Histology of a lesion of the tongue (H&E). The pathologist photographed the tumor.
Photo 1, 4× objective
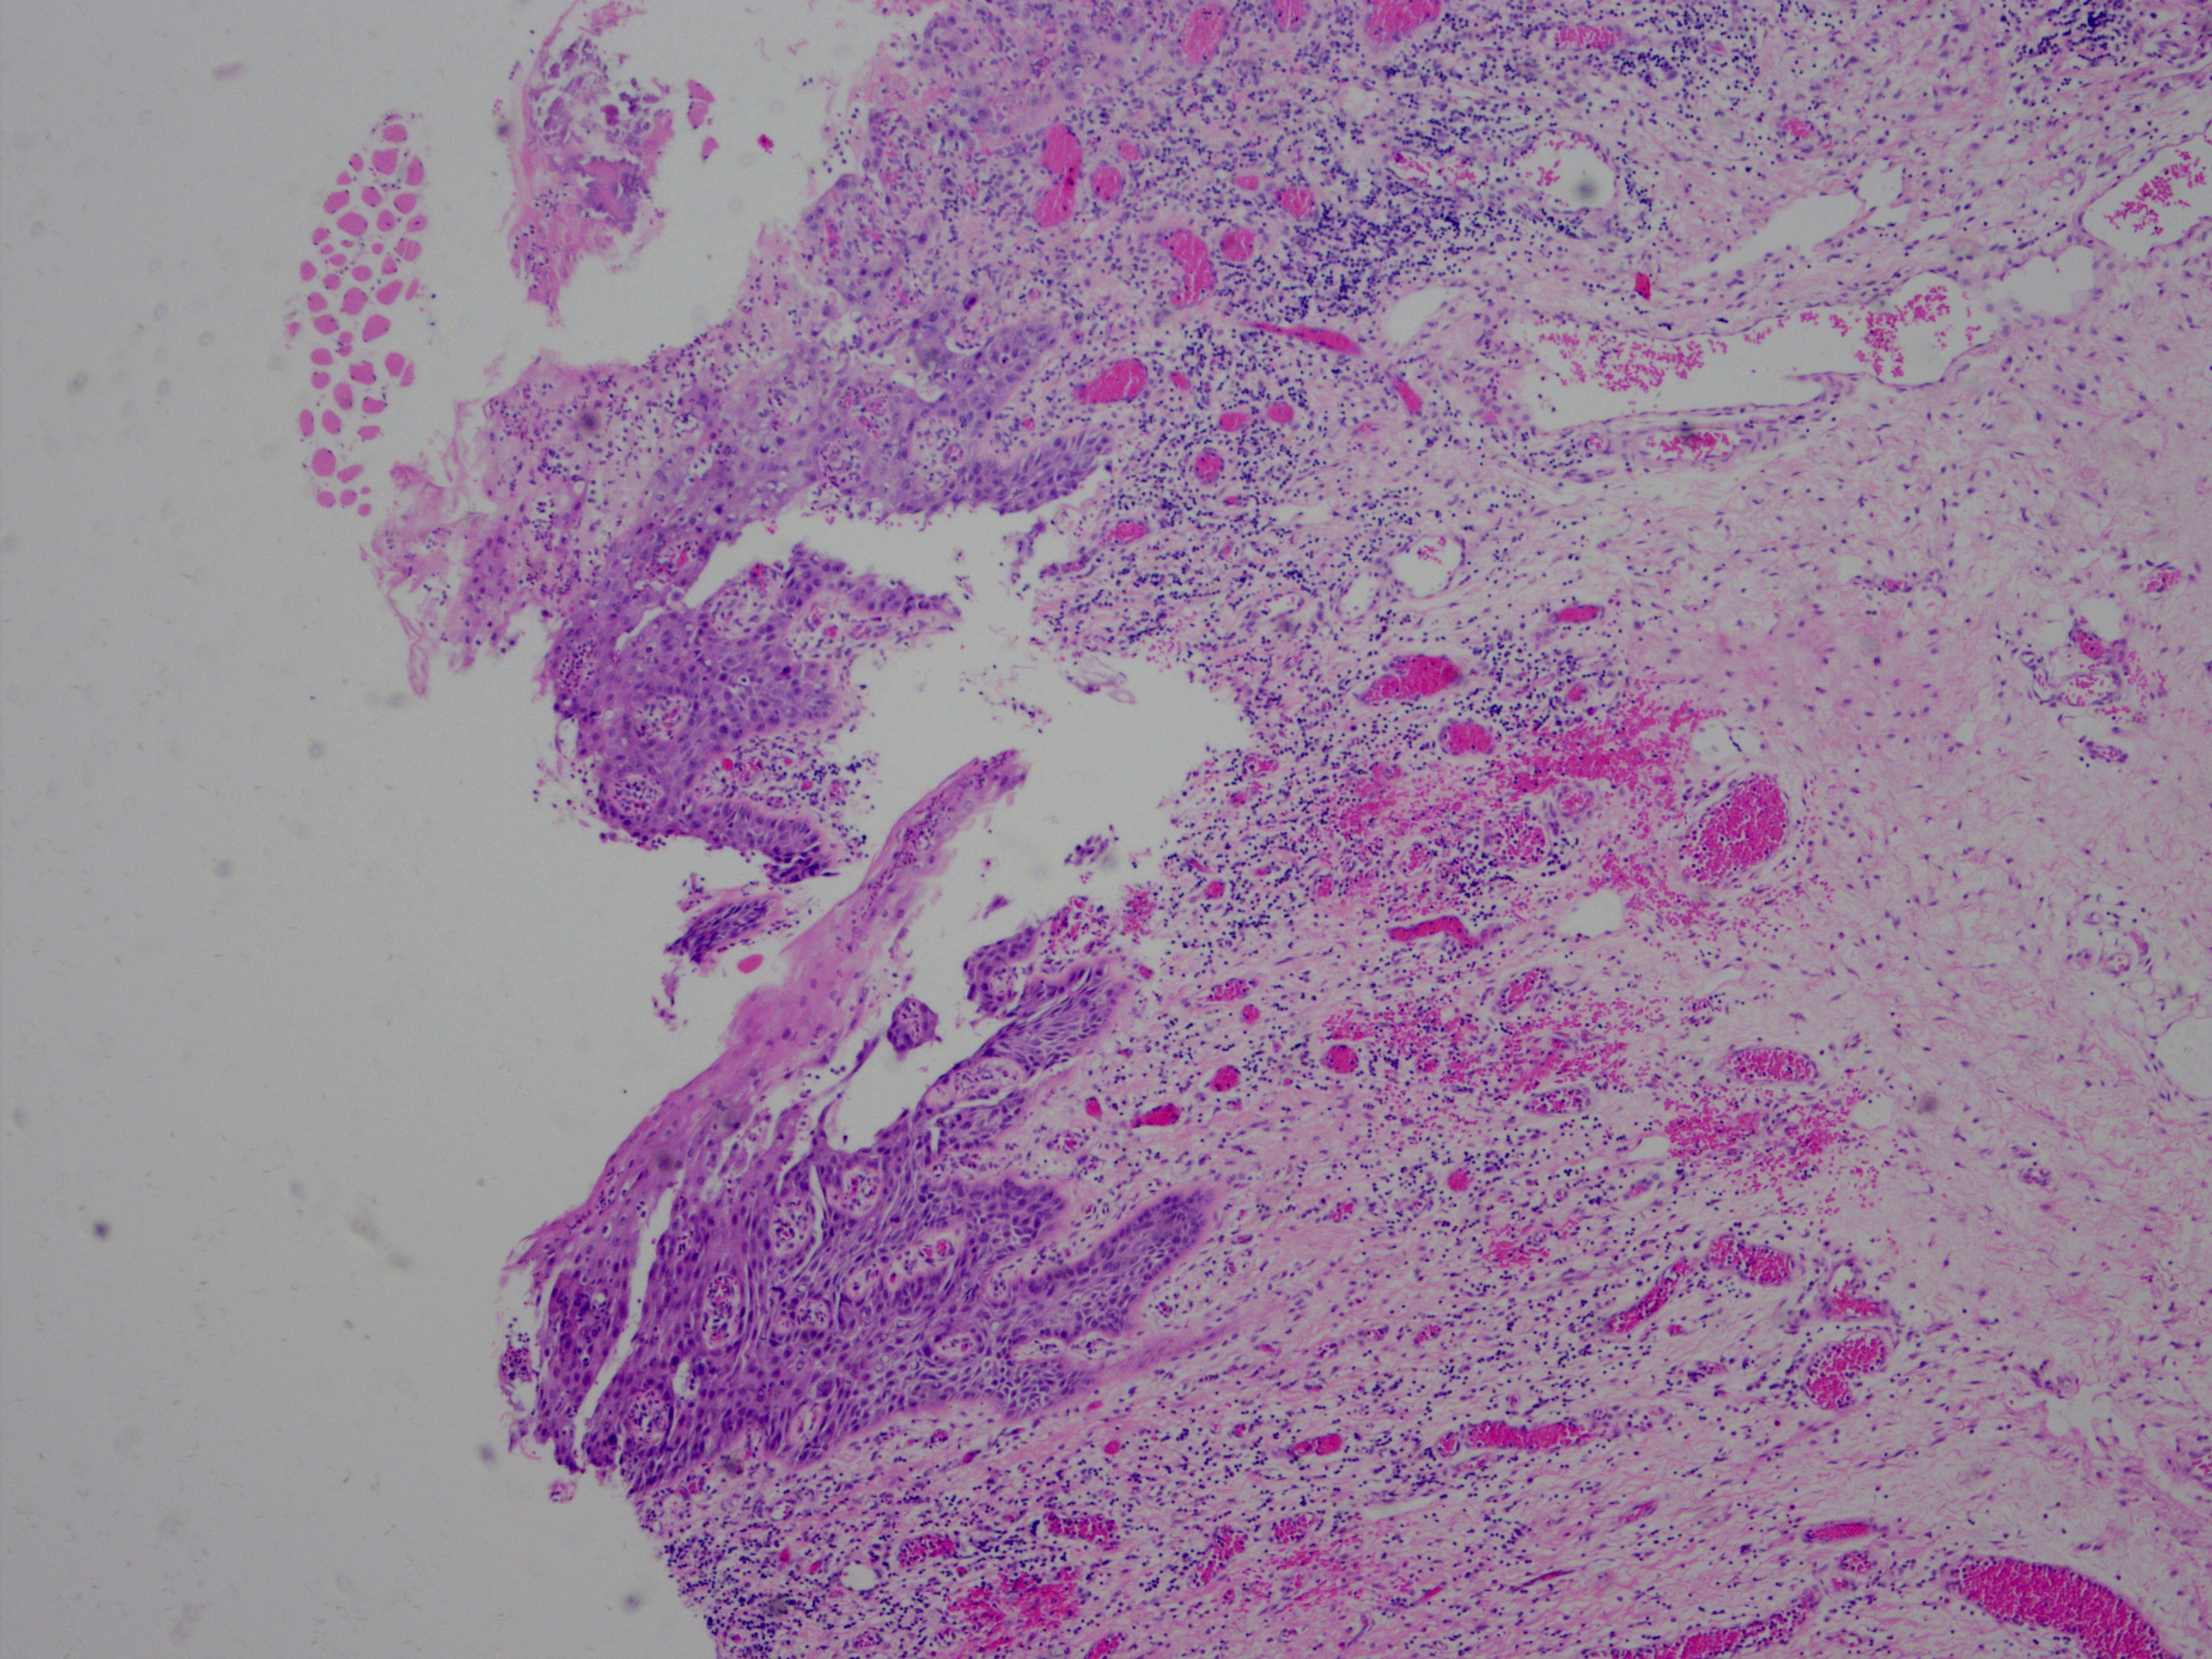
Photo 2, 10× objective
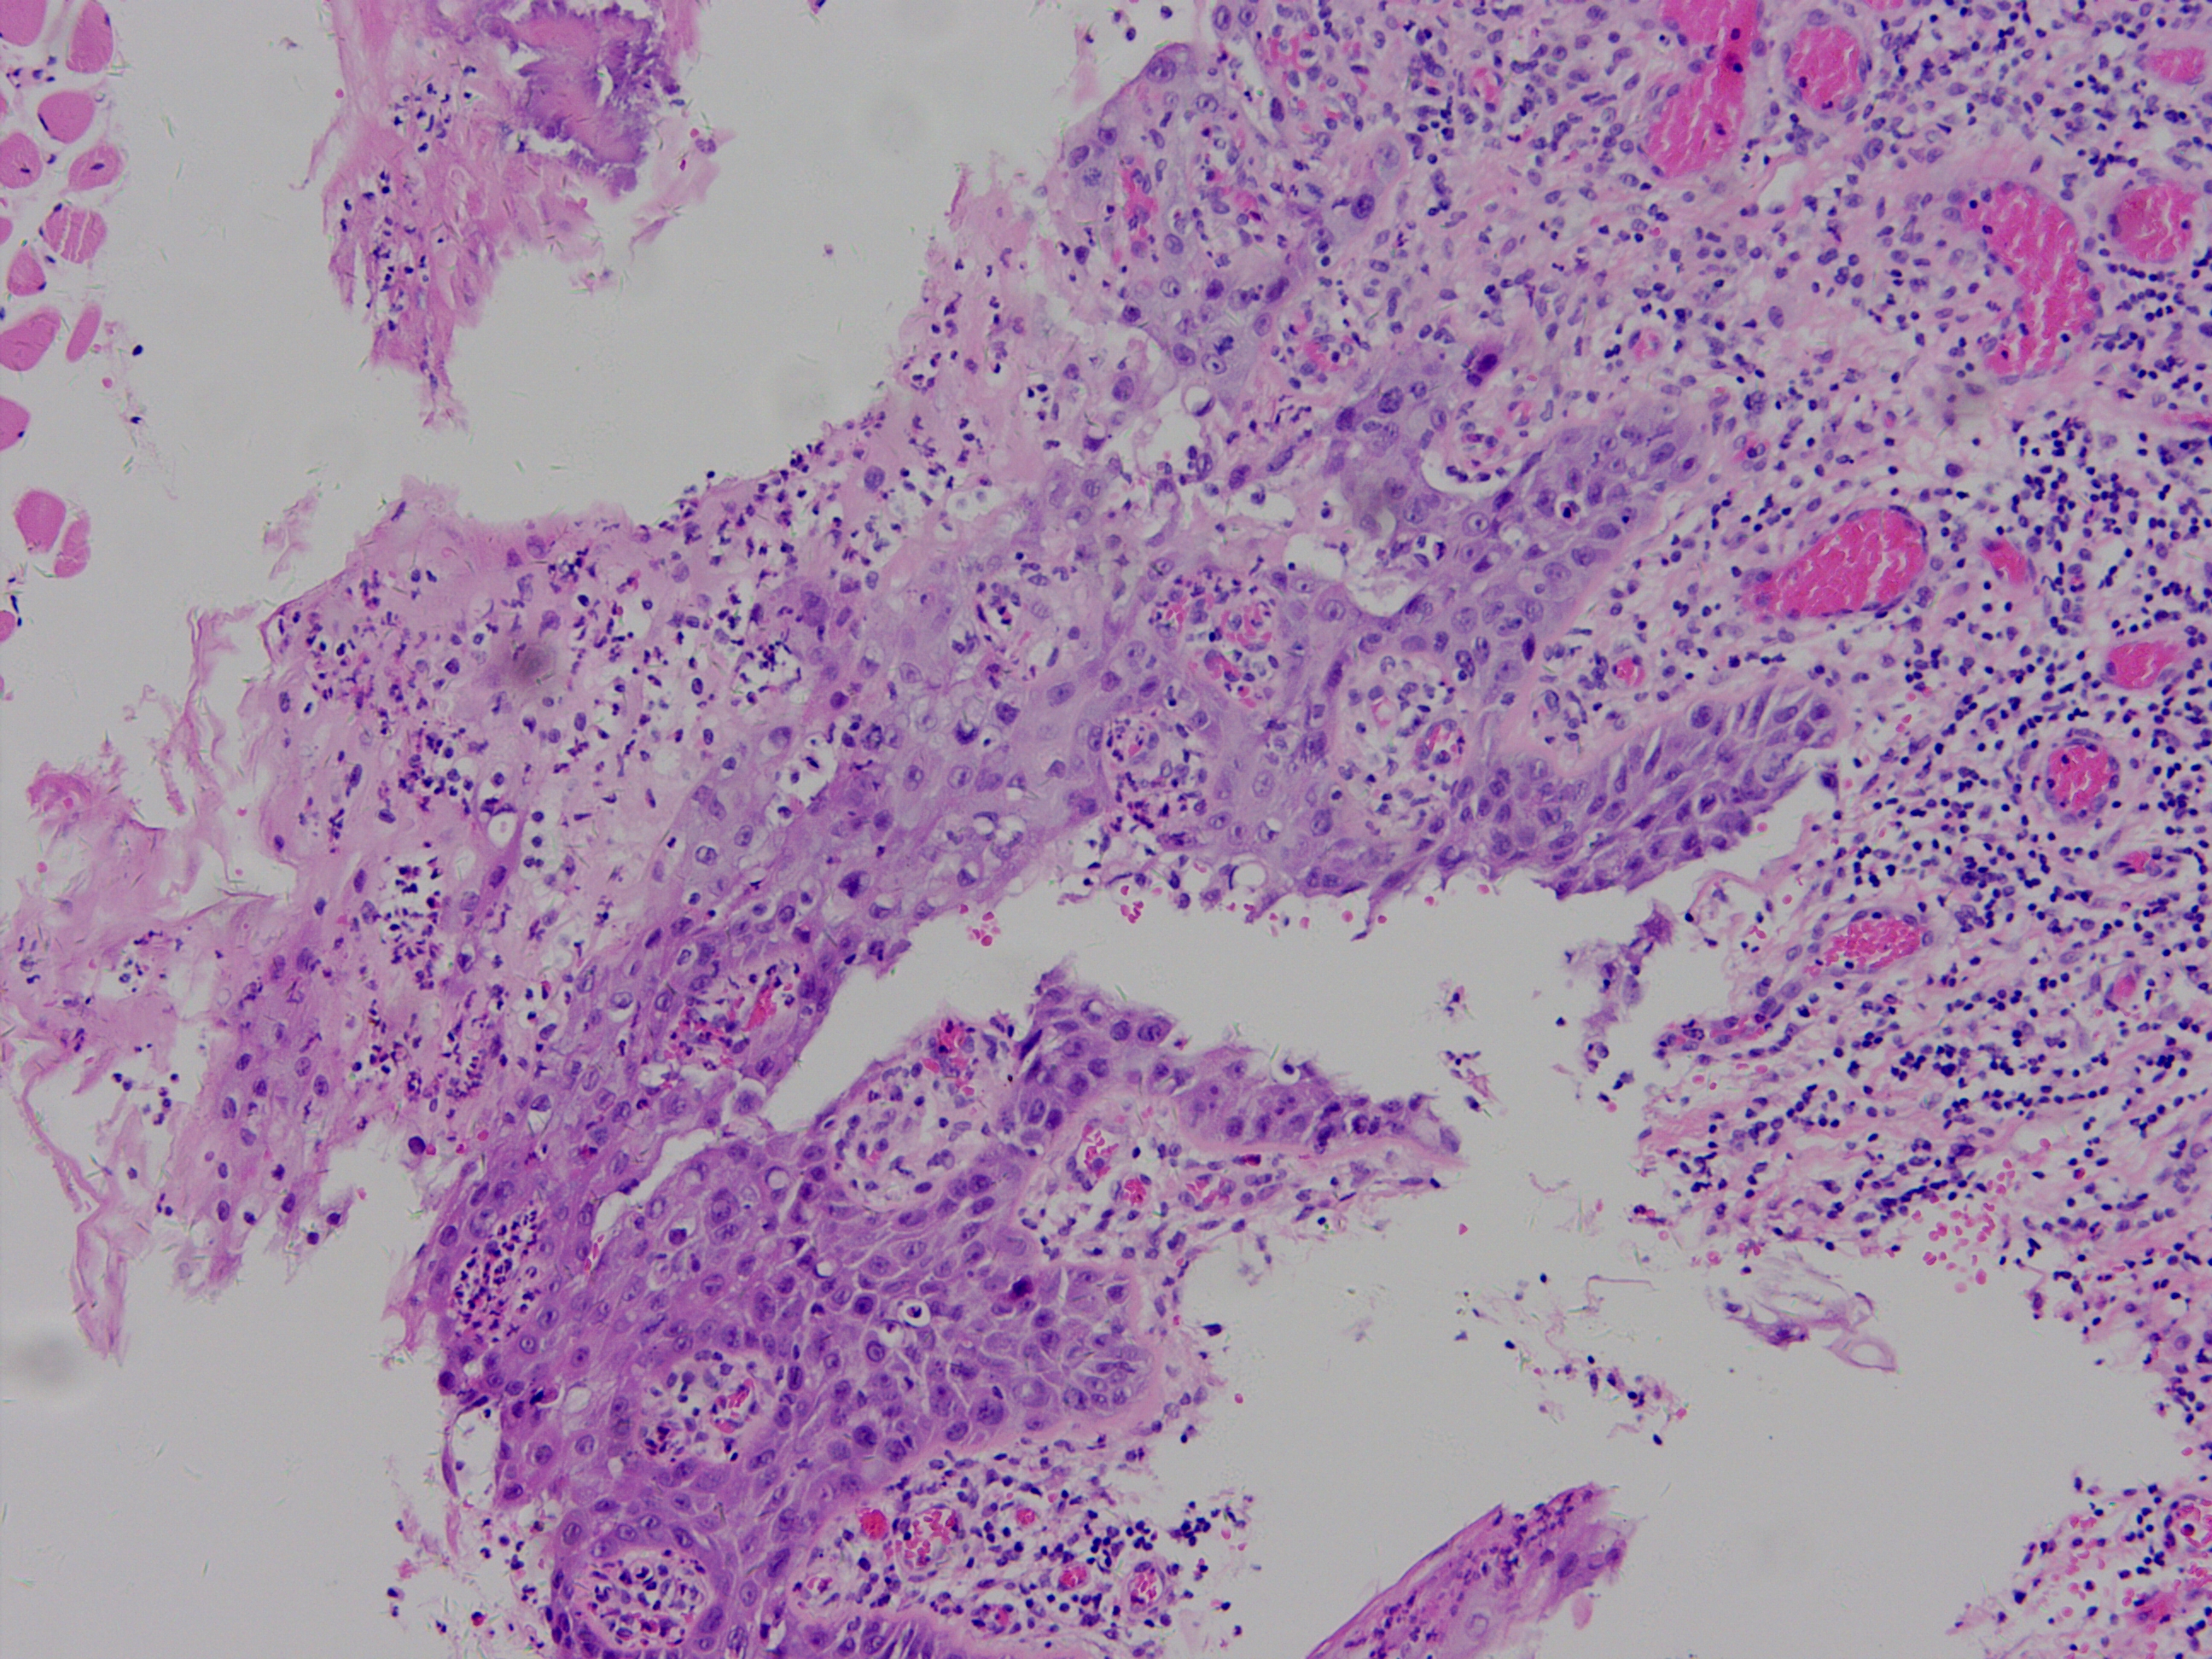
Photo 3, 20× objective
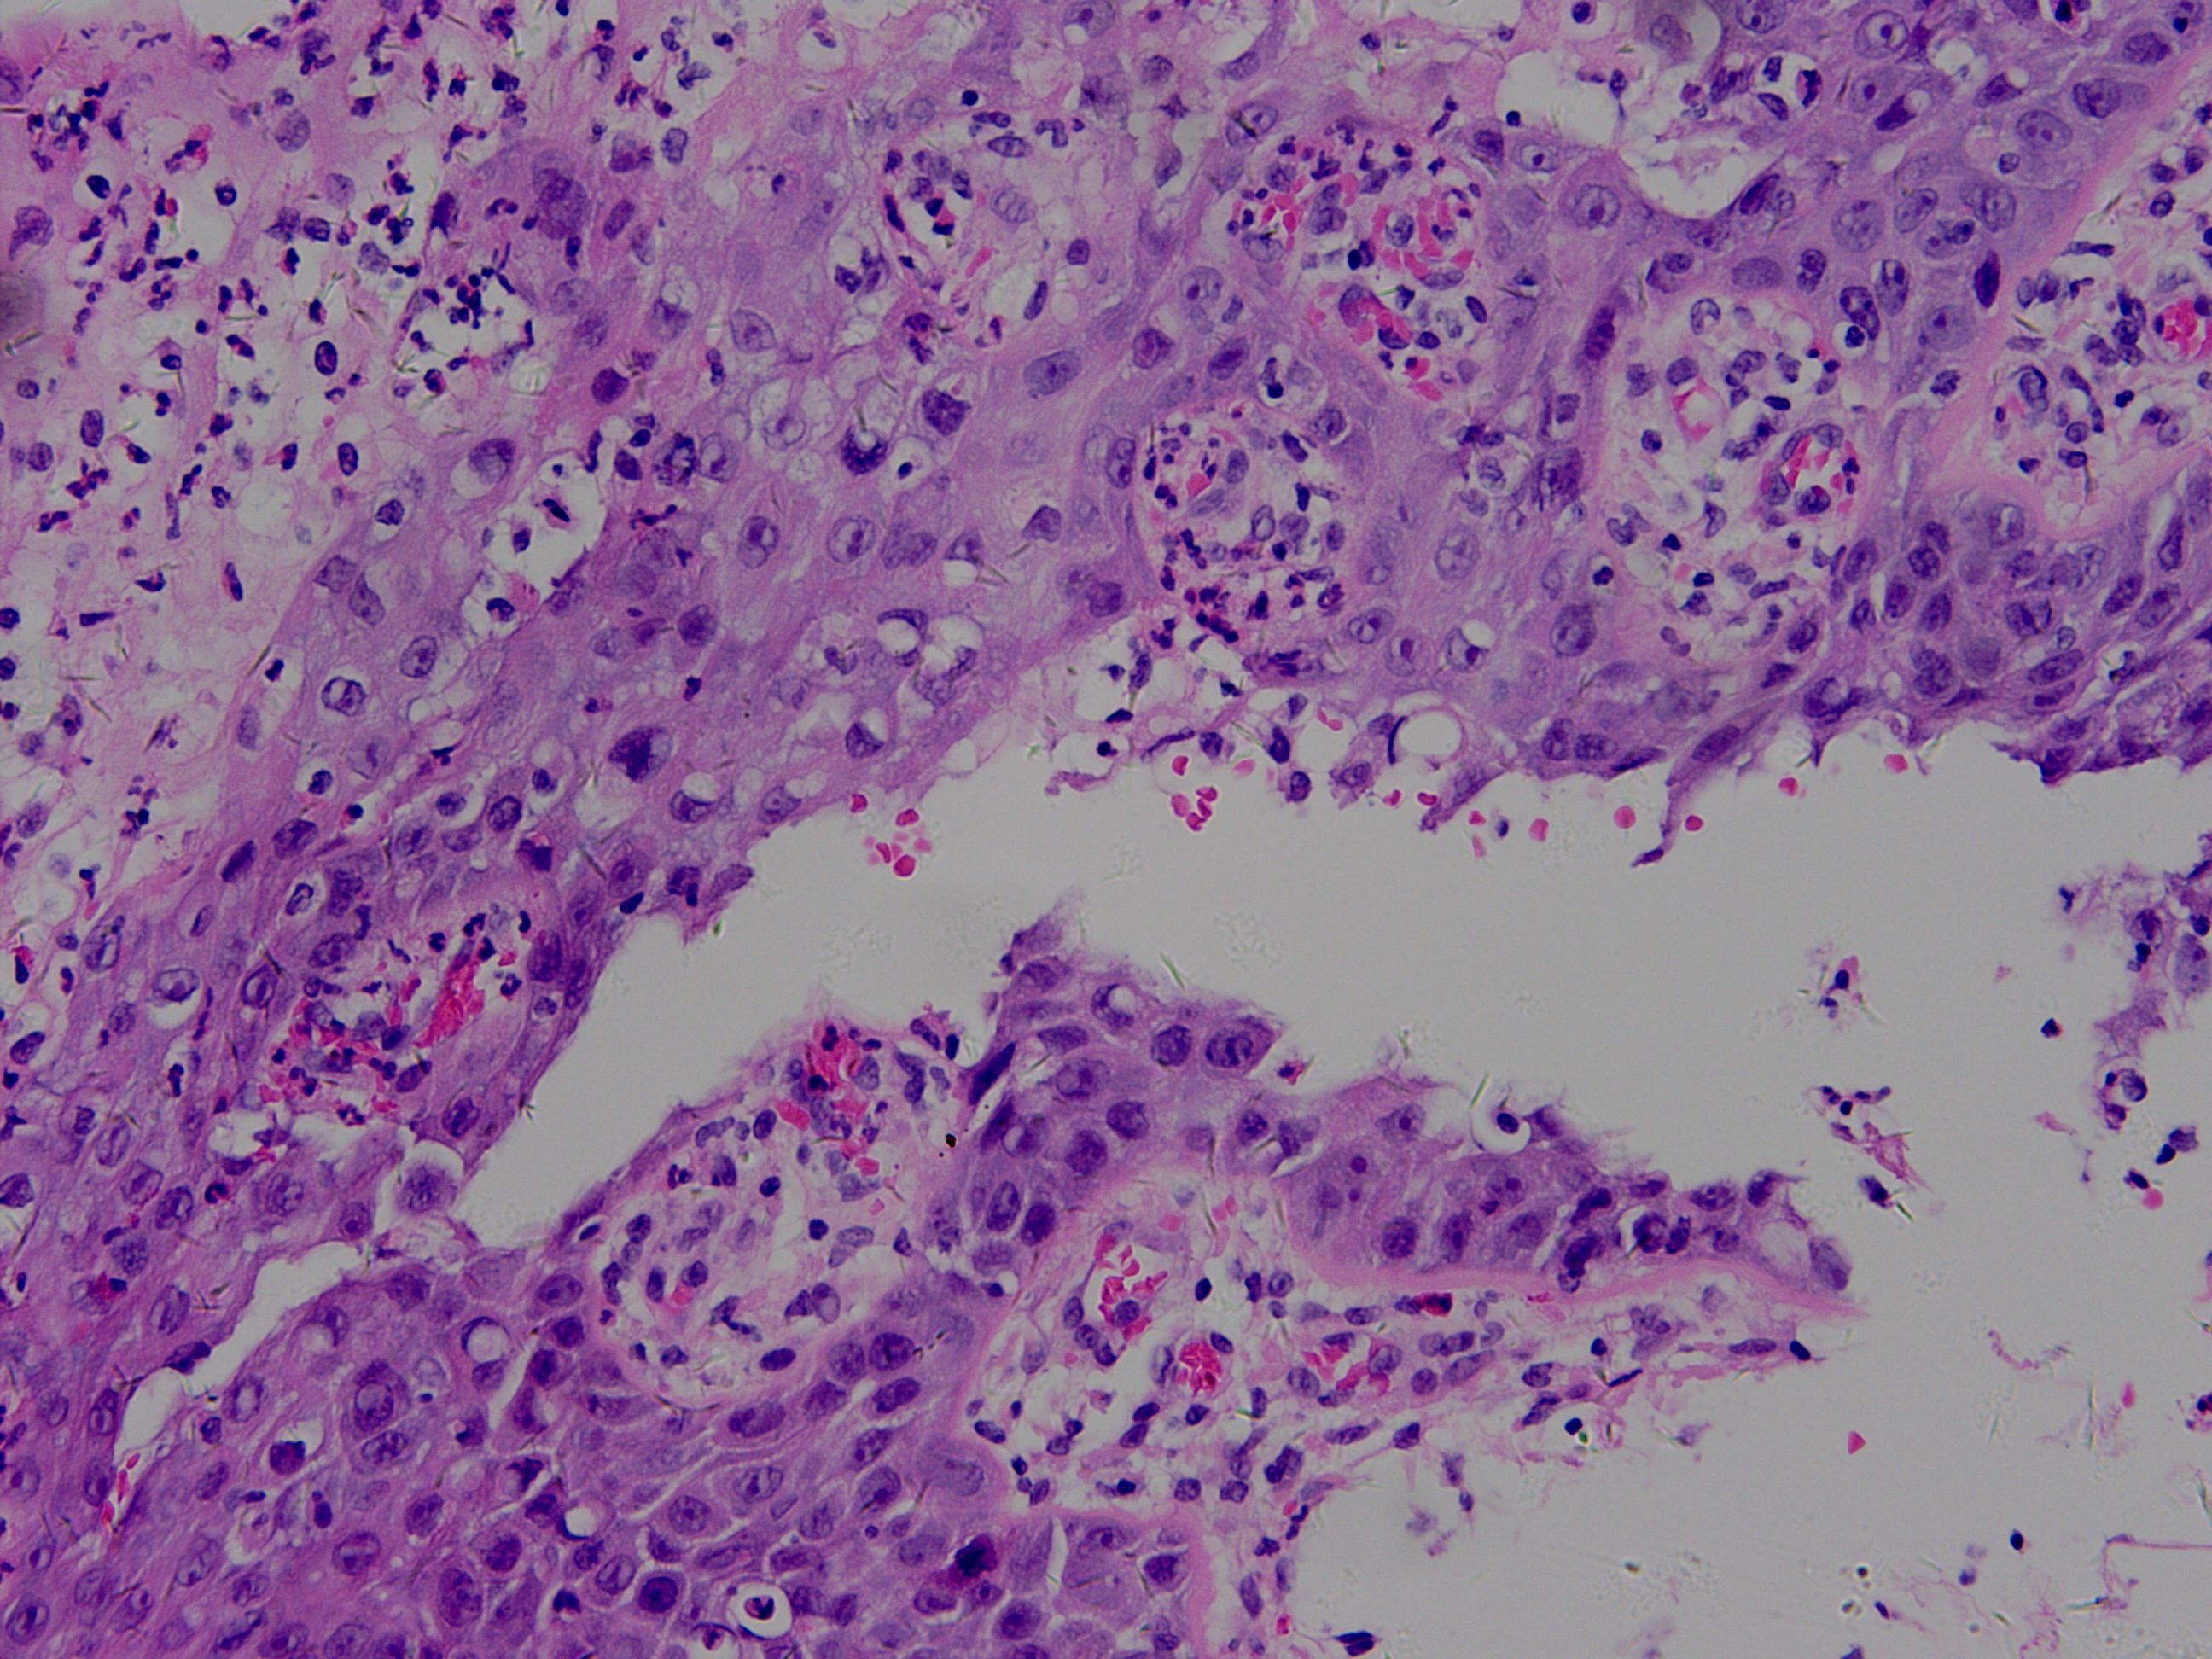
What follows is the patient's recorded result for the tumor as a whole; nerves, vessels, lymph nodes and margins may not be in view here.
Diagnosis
Moderately differentiated squamous cell carcinoma (G2).
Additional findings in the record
The record does not list vascular invasion, perineural invasion or regional lymph node metastasis. The record gives the surgical margin as negative.